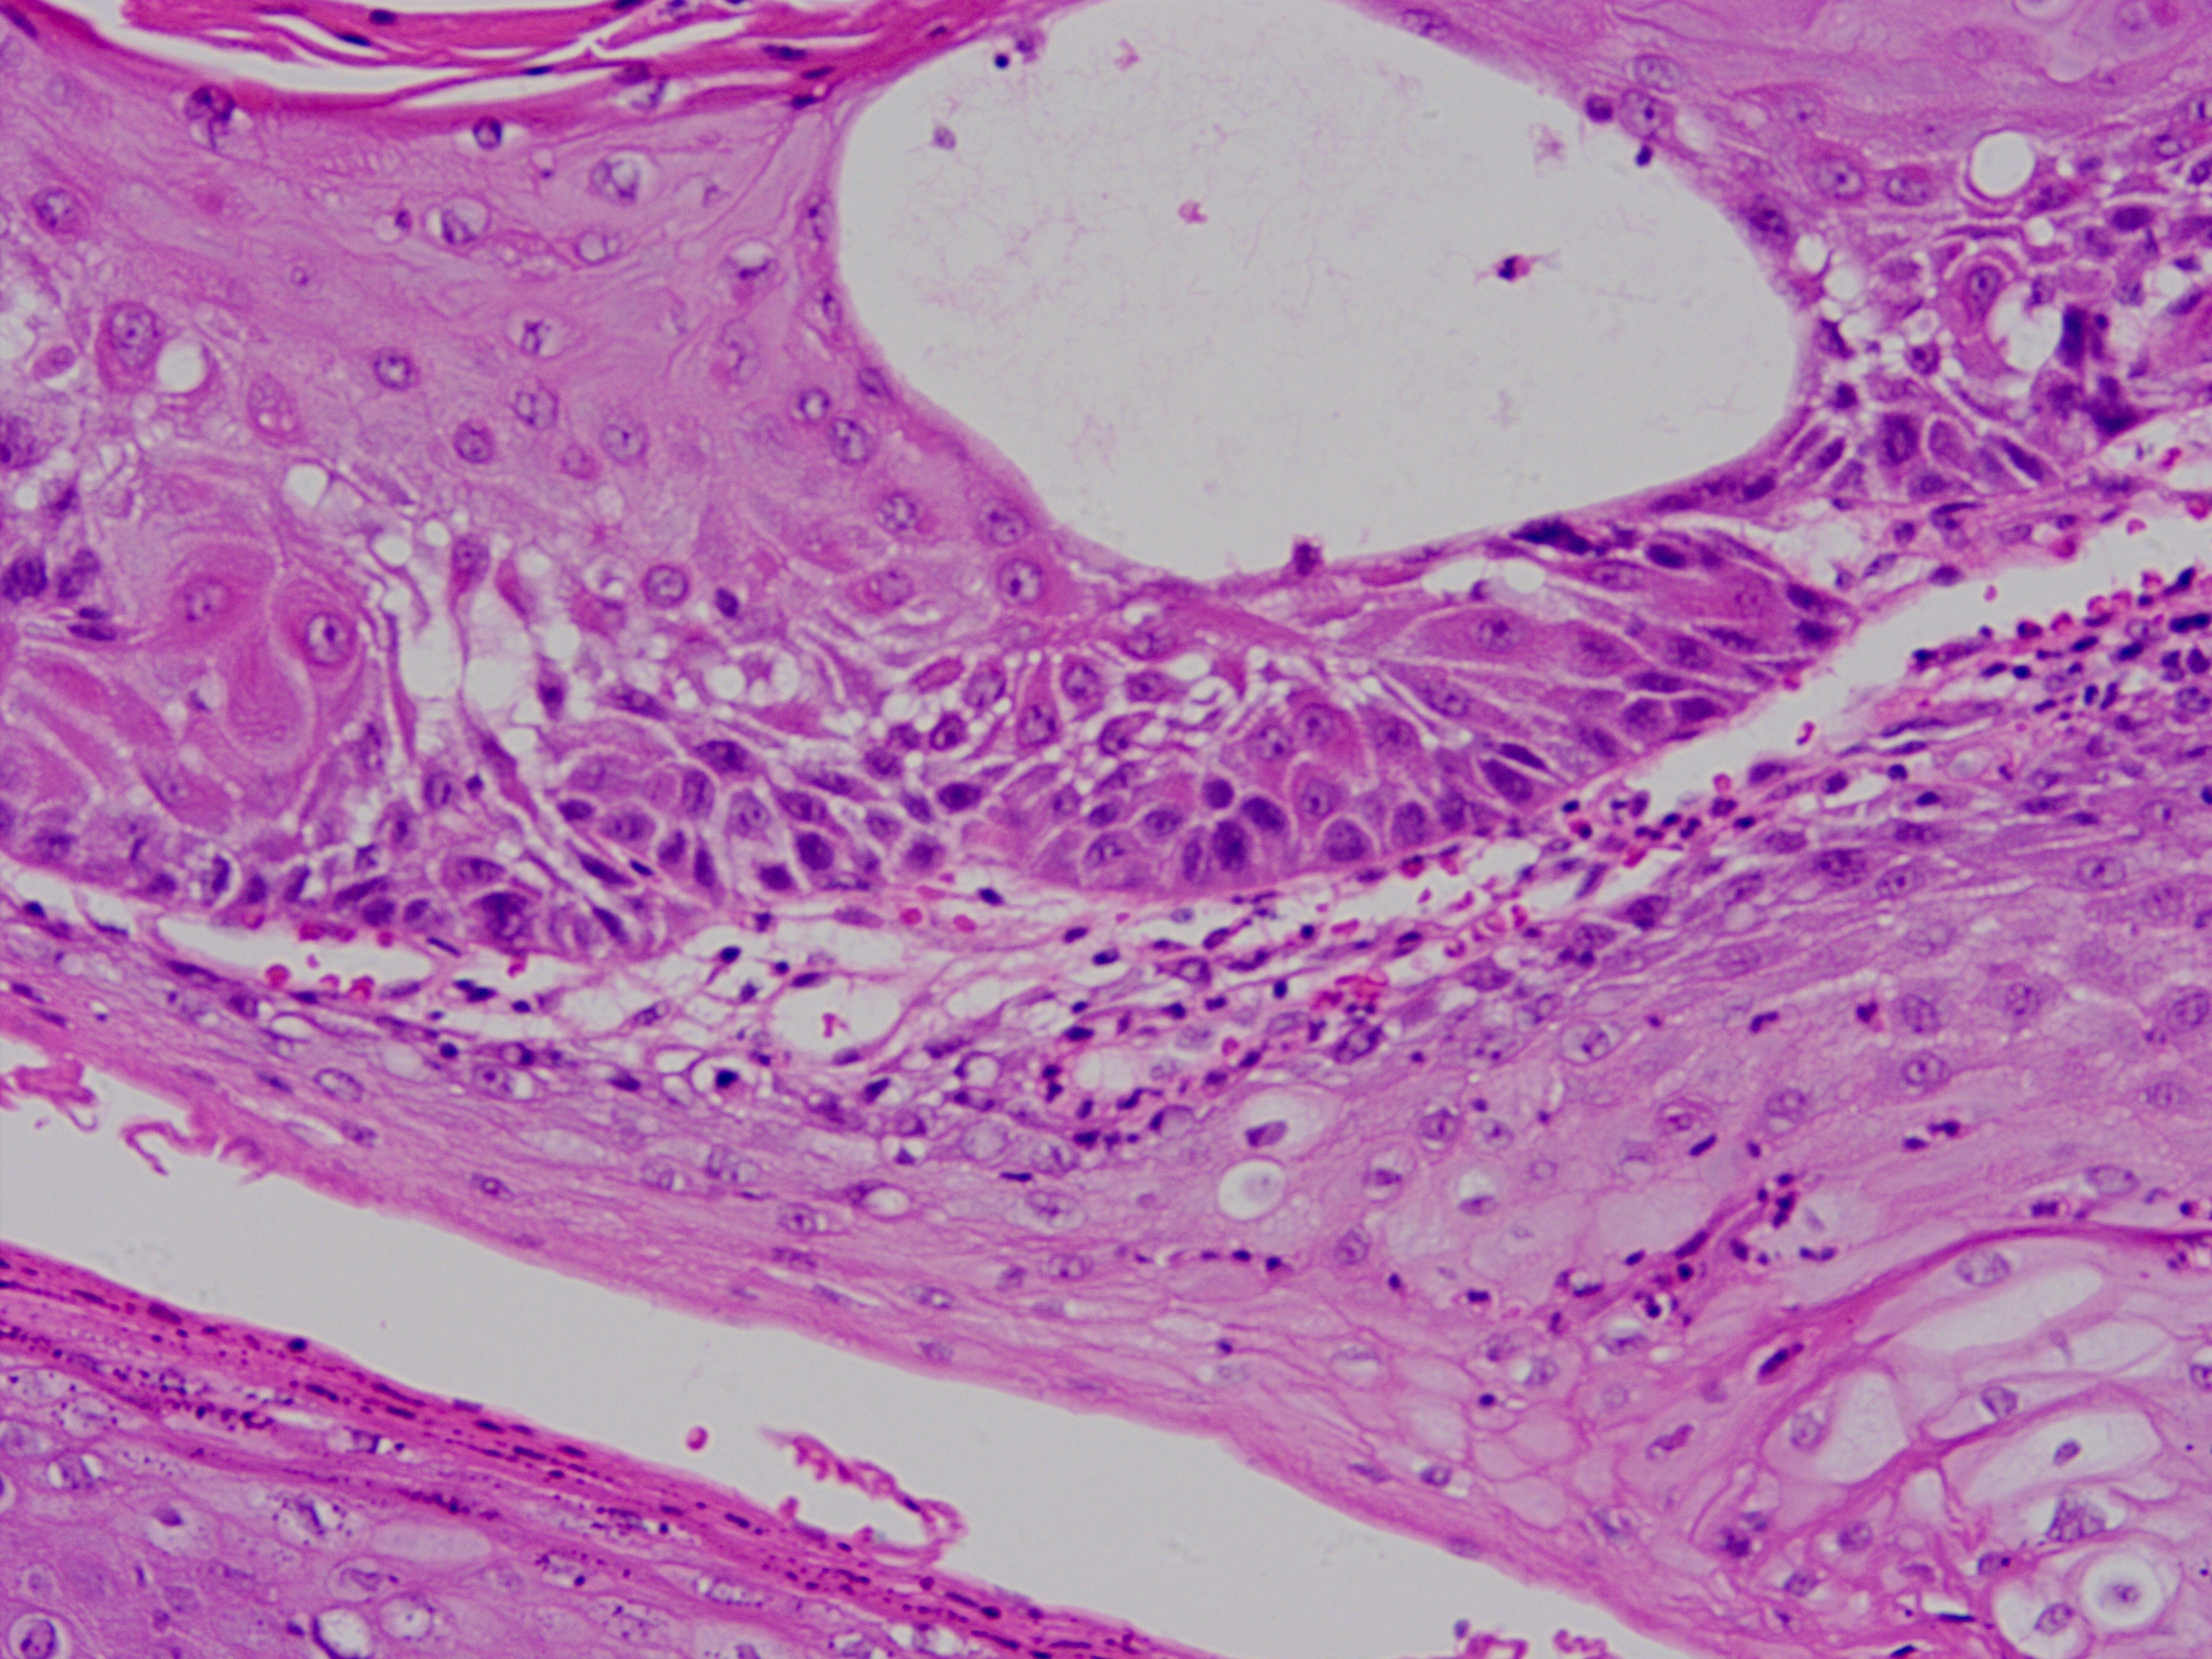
(H&E, original magnification x200)
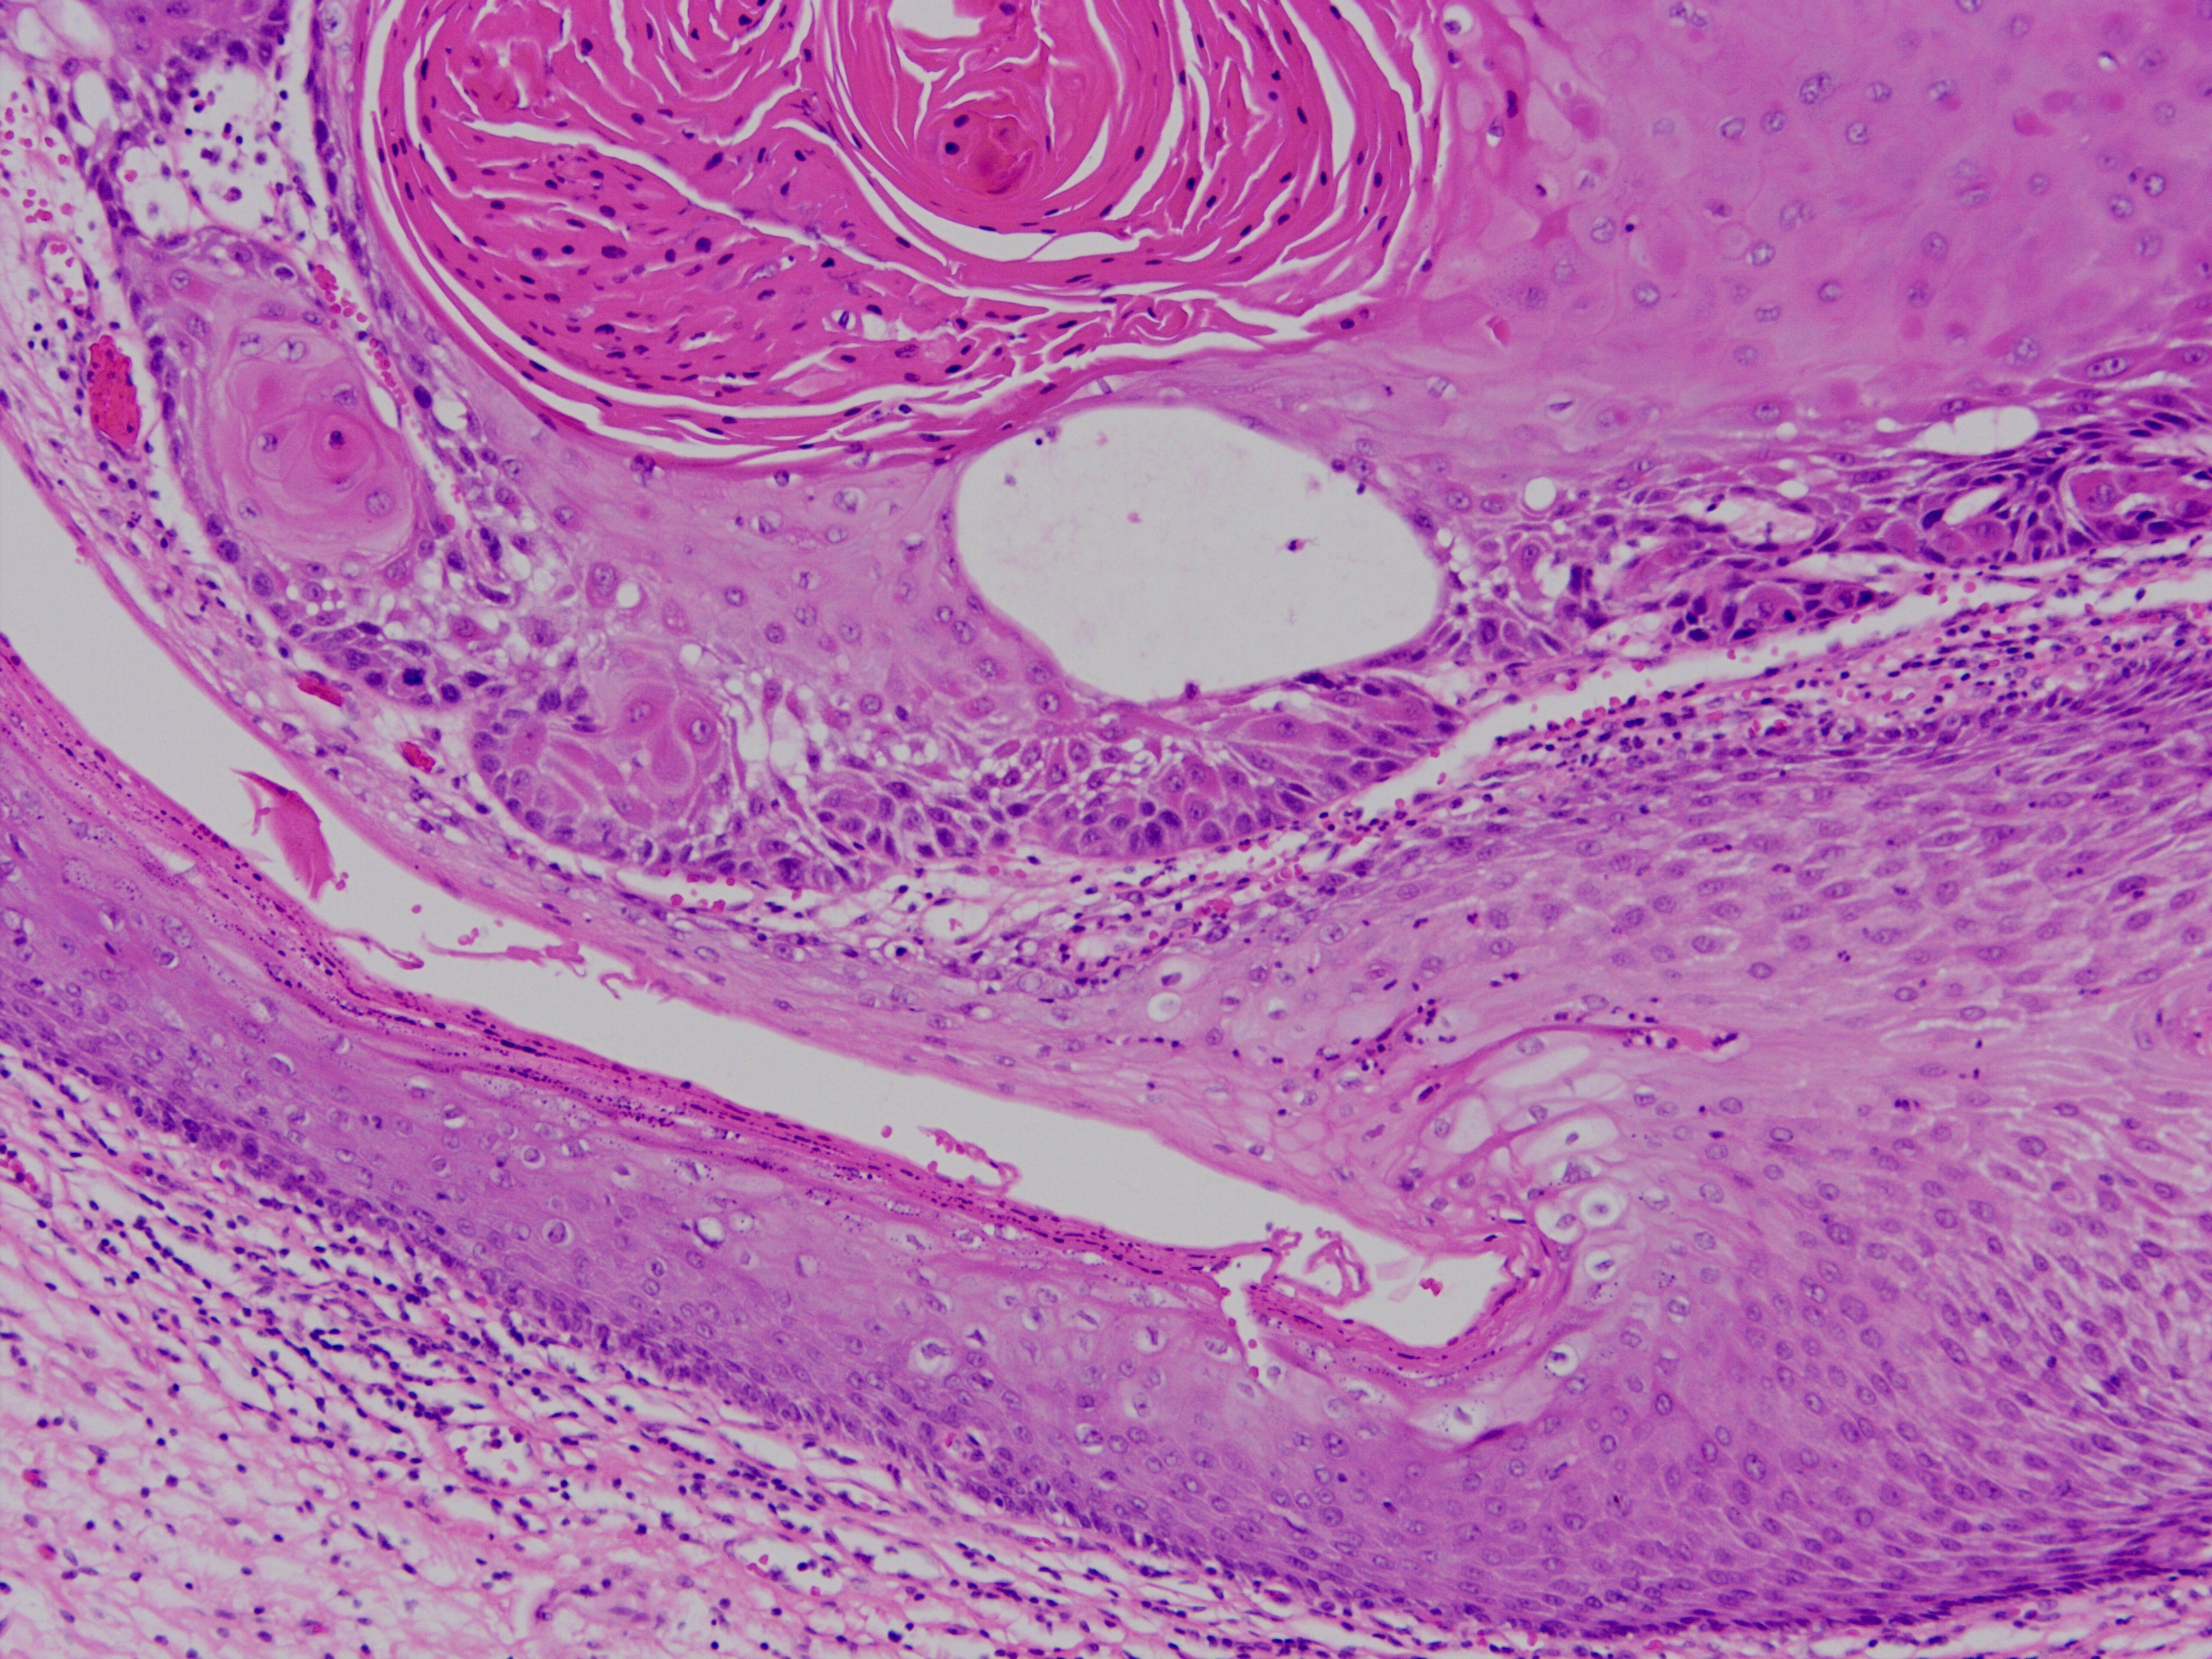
(H&E, original magnification x100)
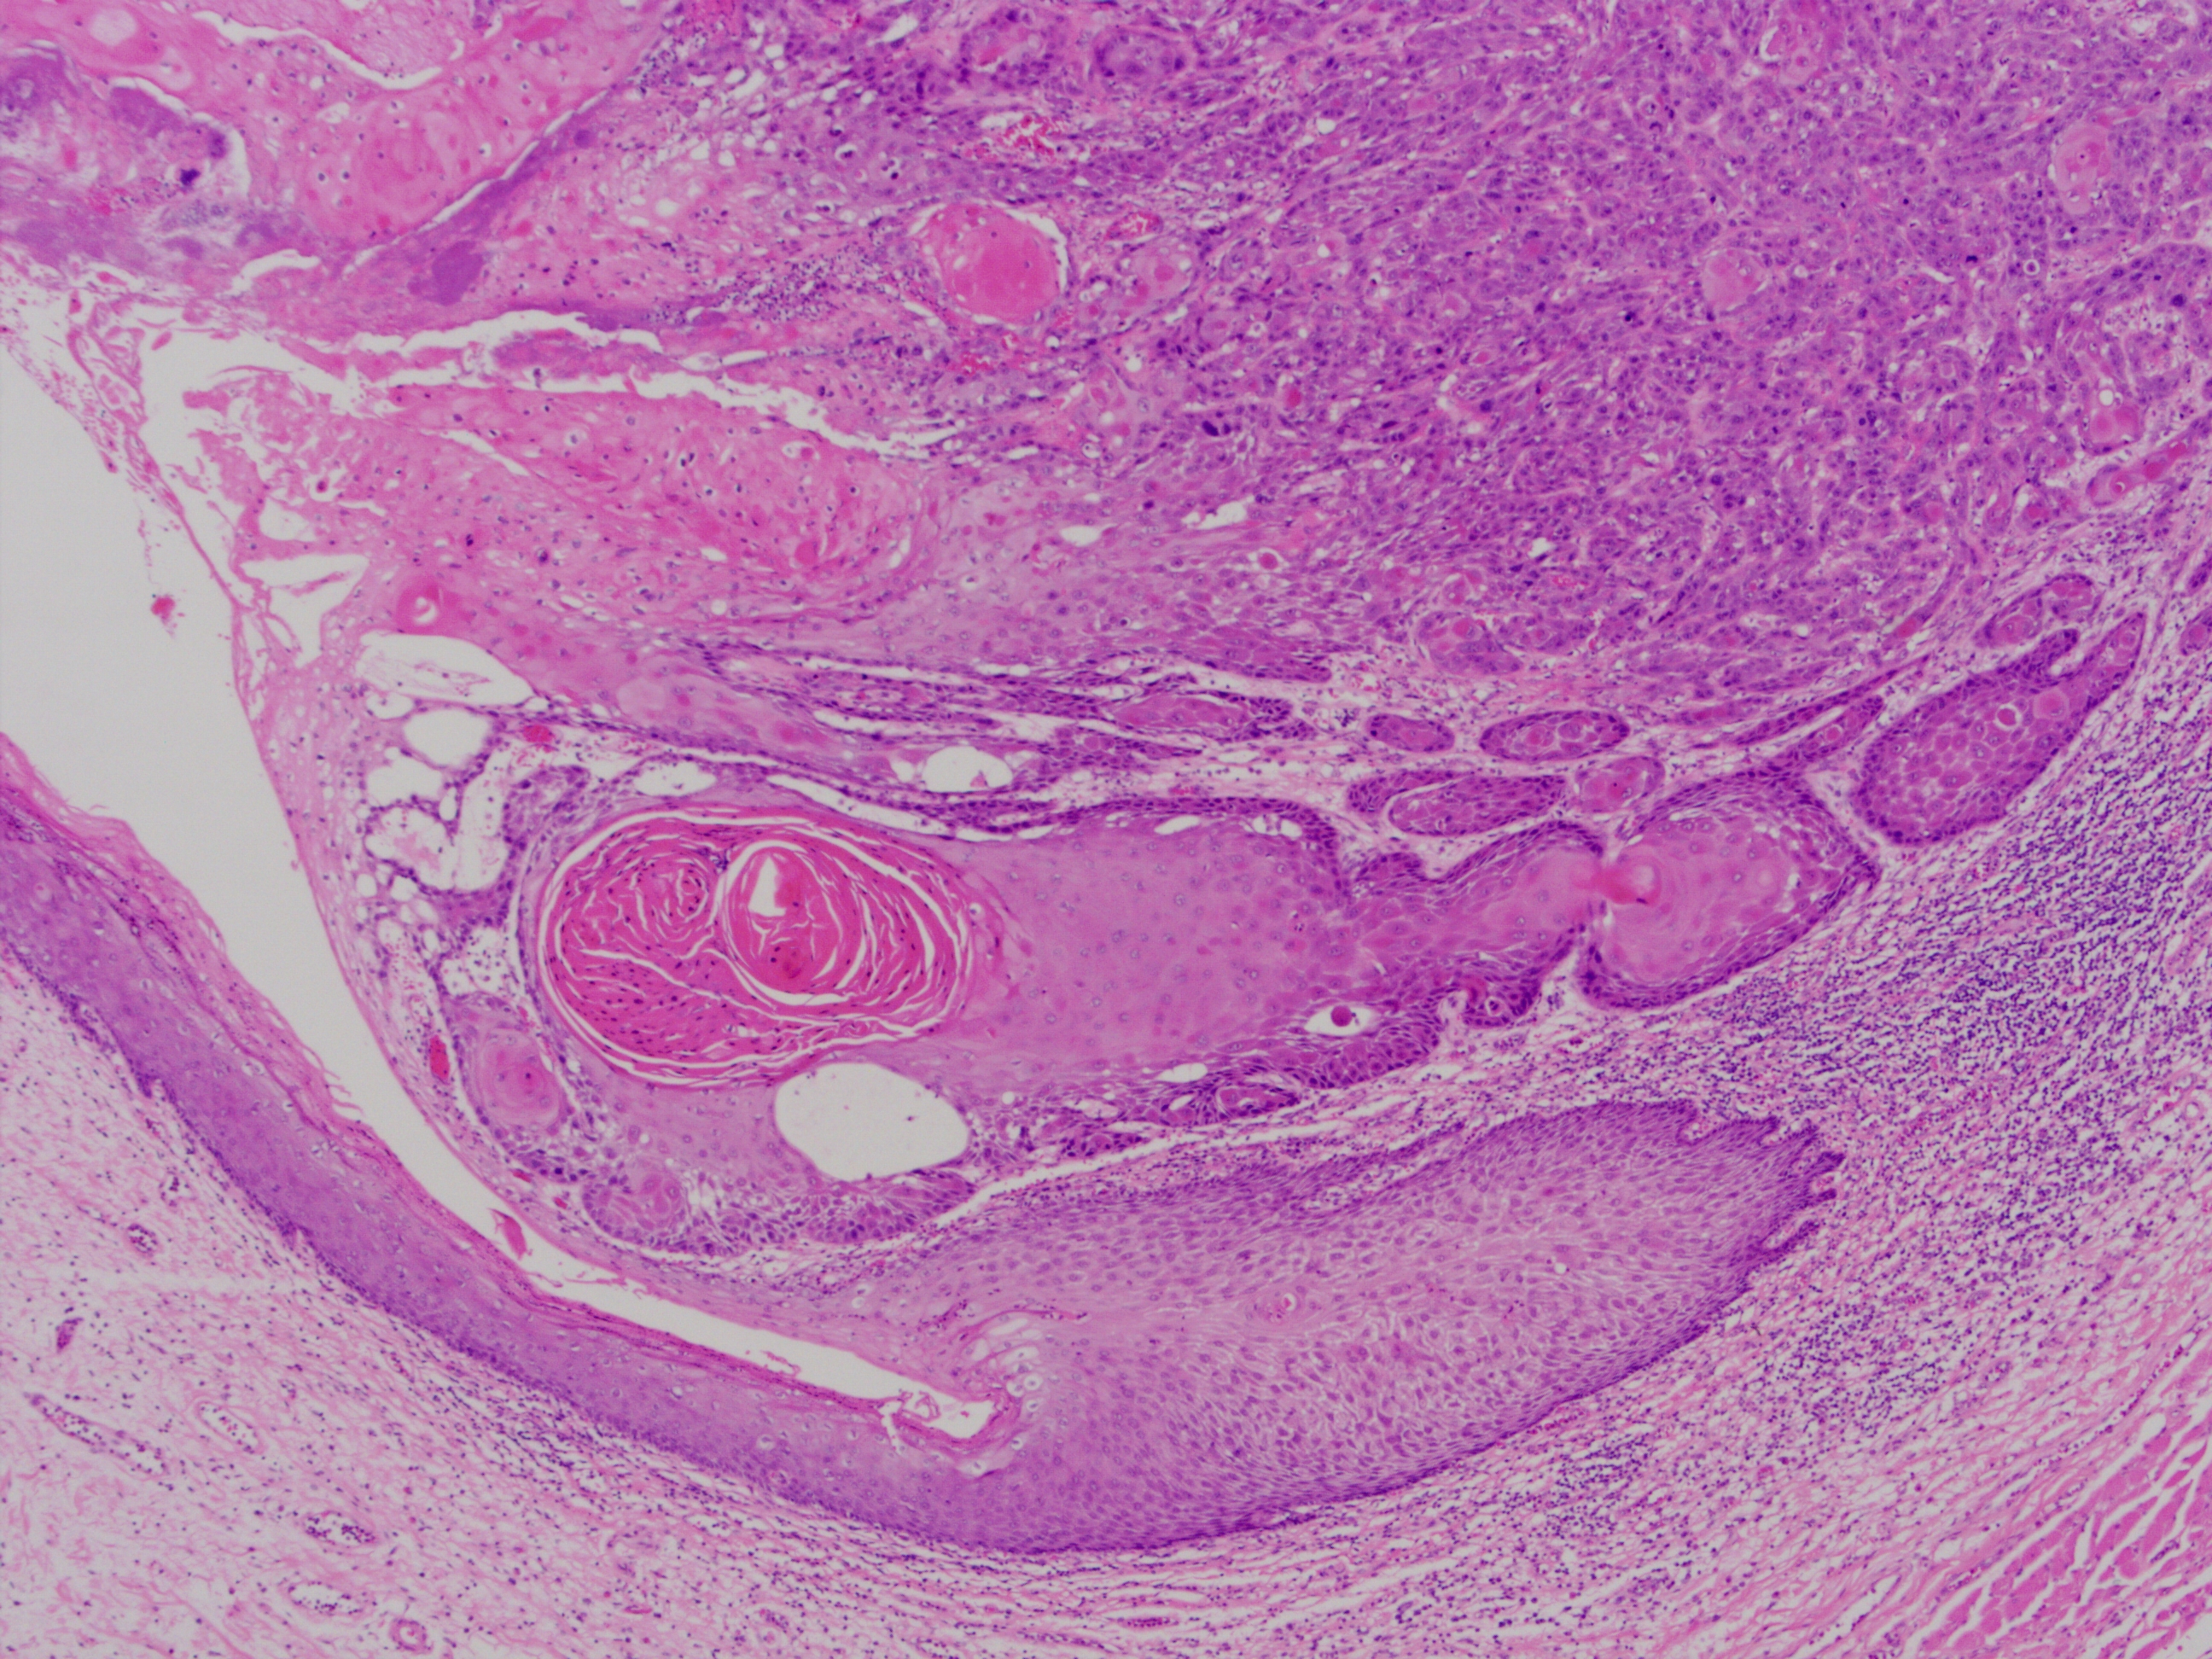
(H&E, original magnification x40)
Light microscopy, hematoxylin and eosin stain, tissue from the gingiva or jaw. In view is the tumor.
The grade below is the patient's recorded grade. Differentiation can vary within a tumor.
Diagnosis: squamous cell carcinoma
Histologic grade: moderately differentiated